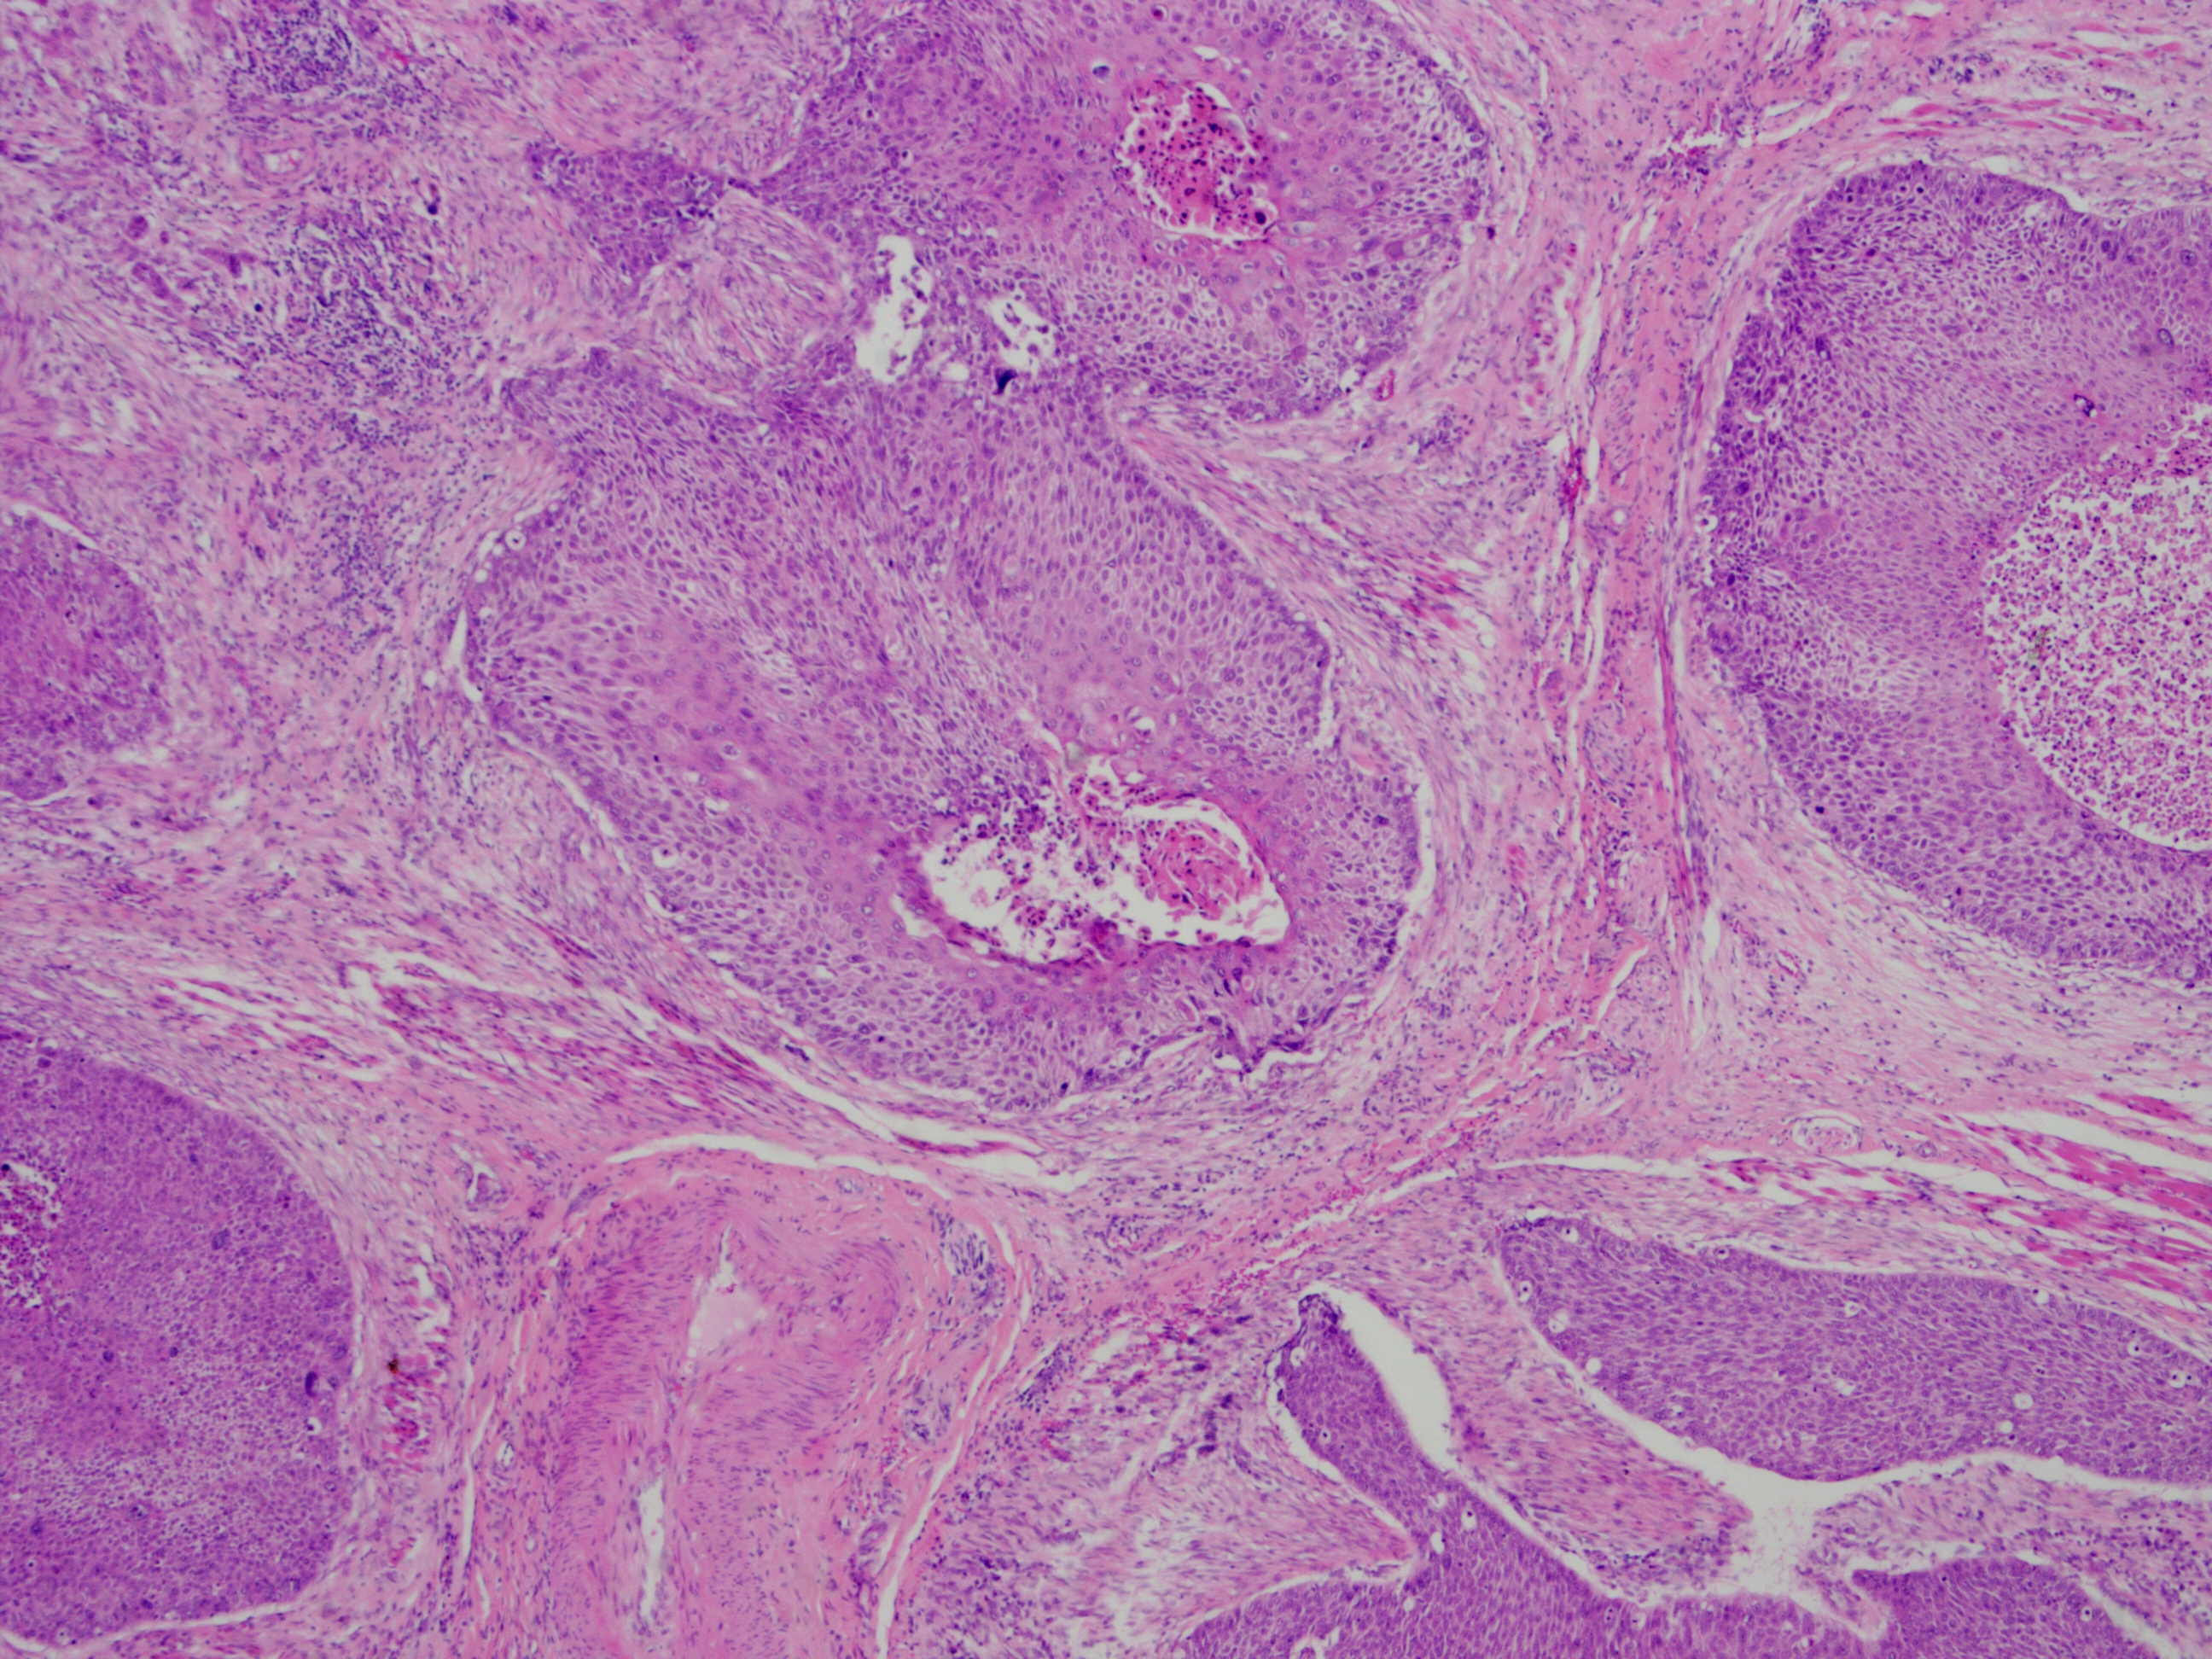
Figure 1. H&E, 4× objective.
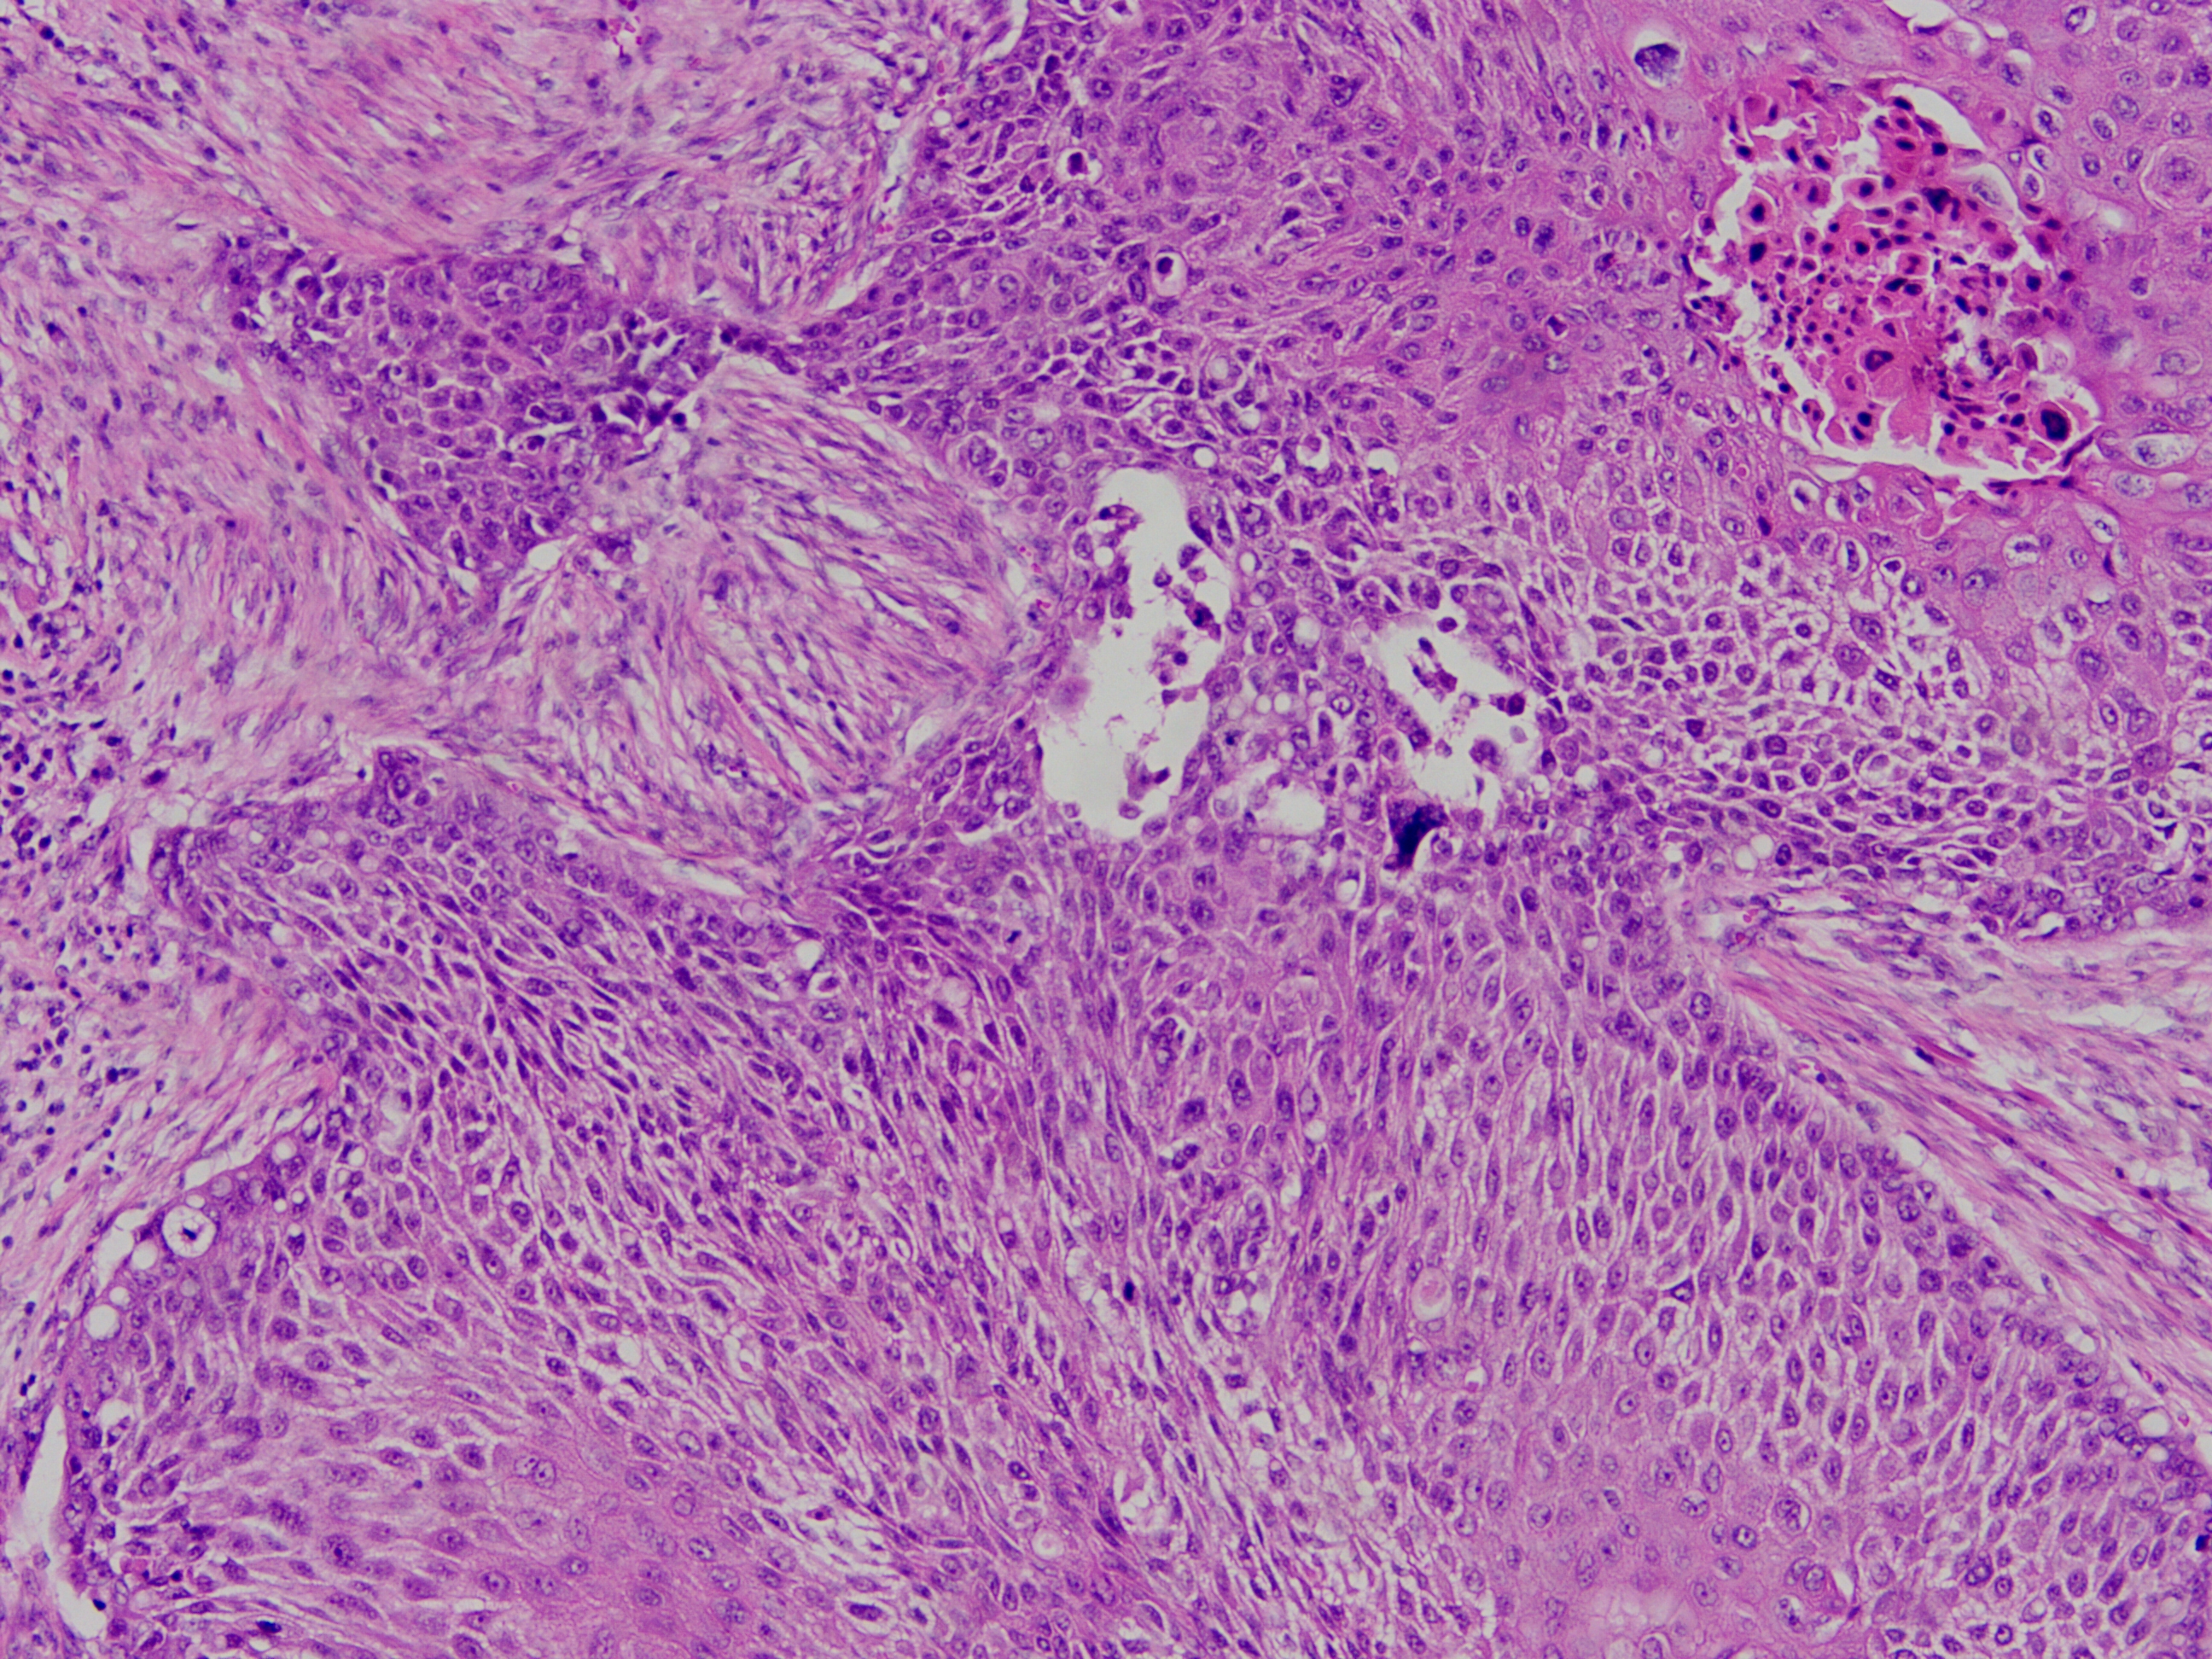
Figure 2. H&E, 10× objective.
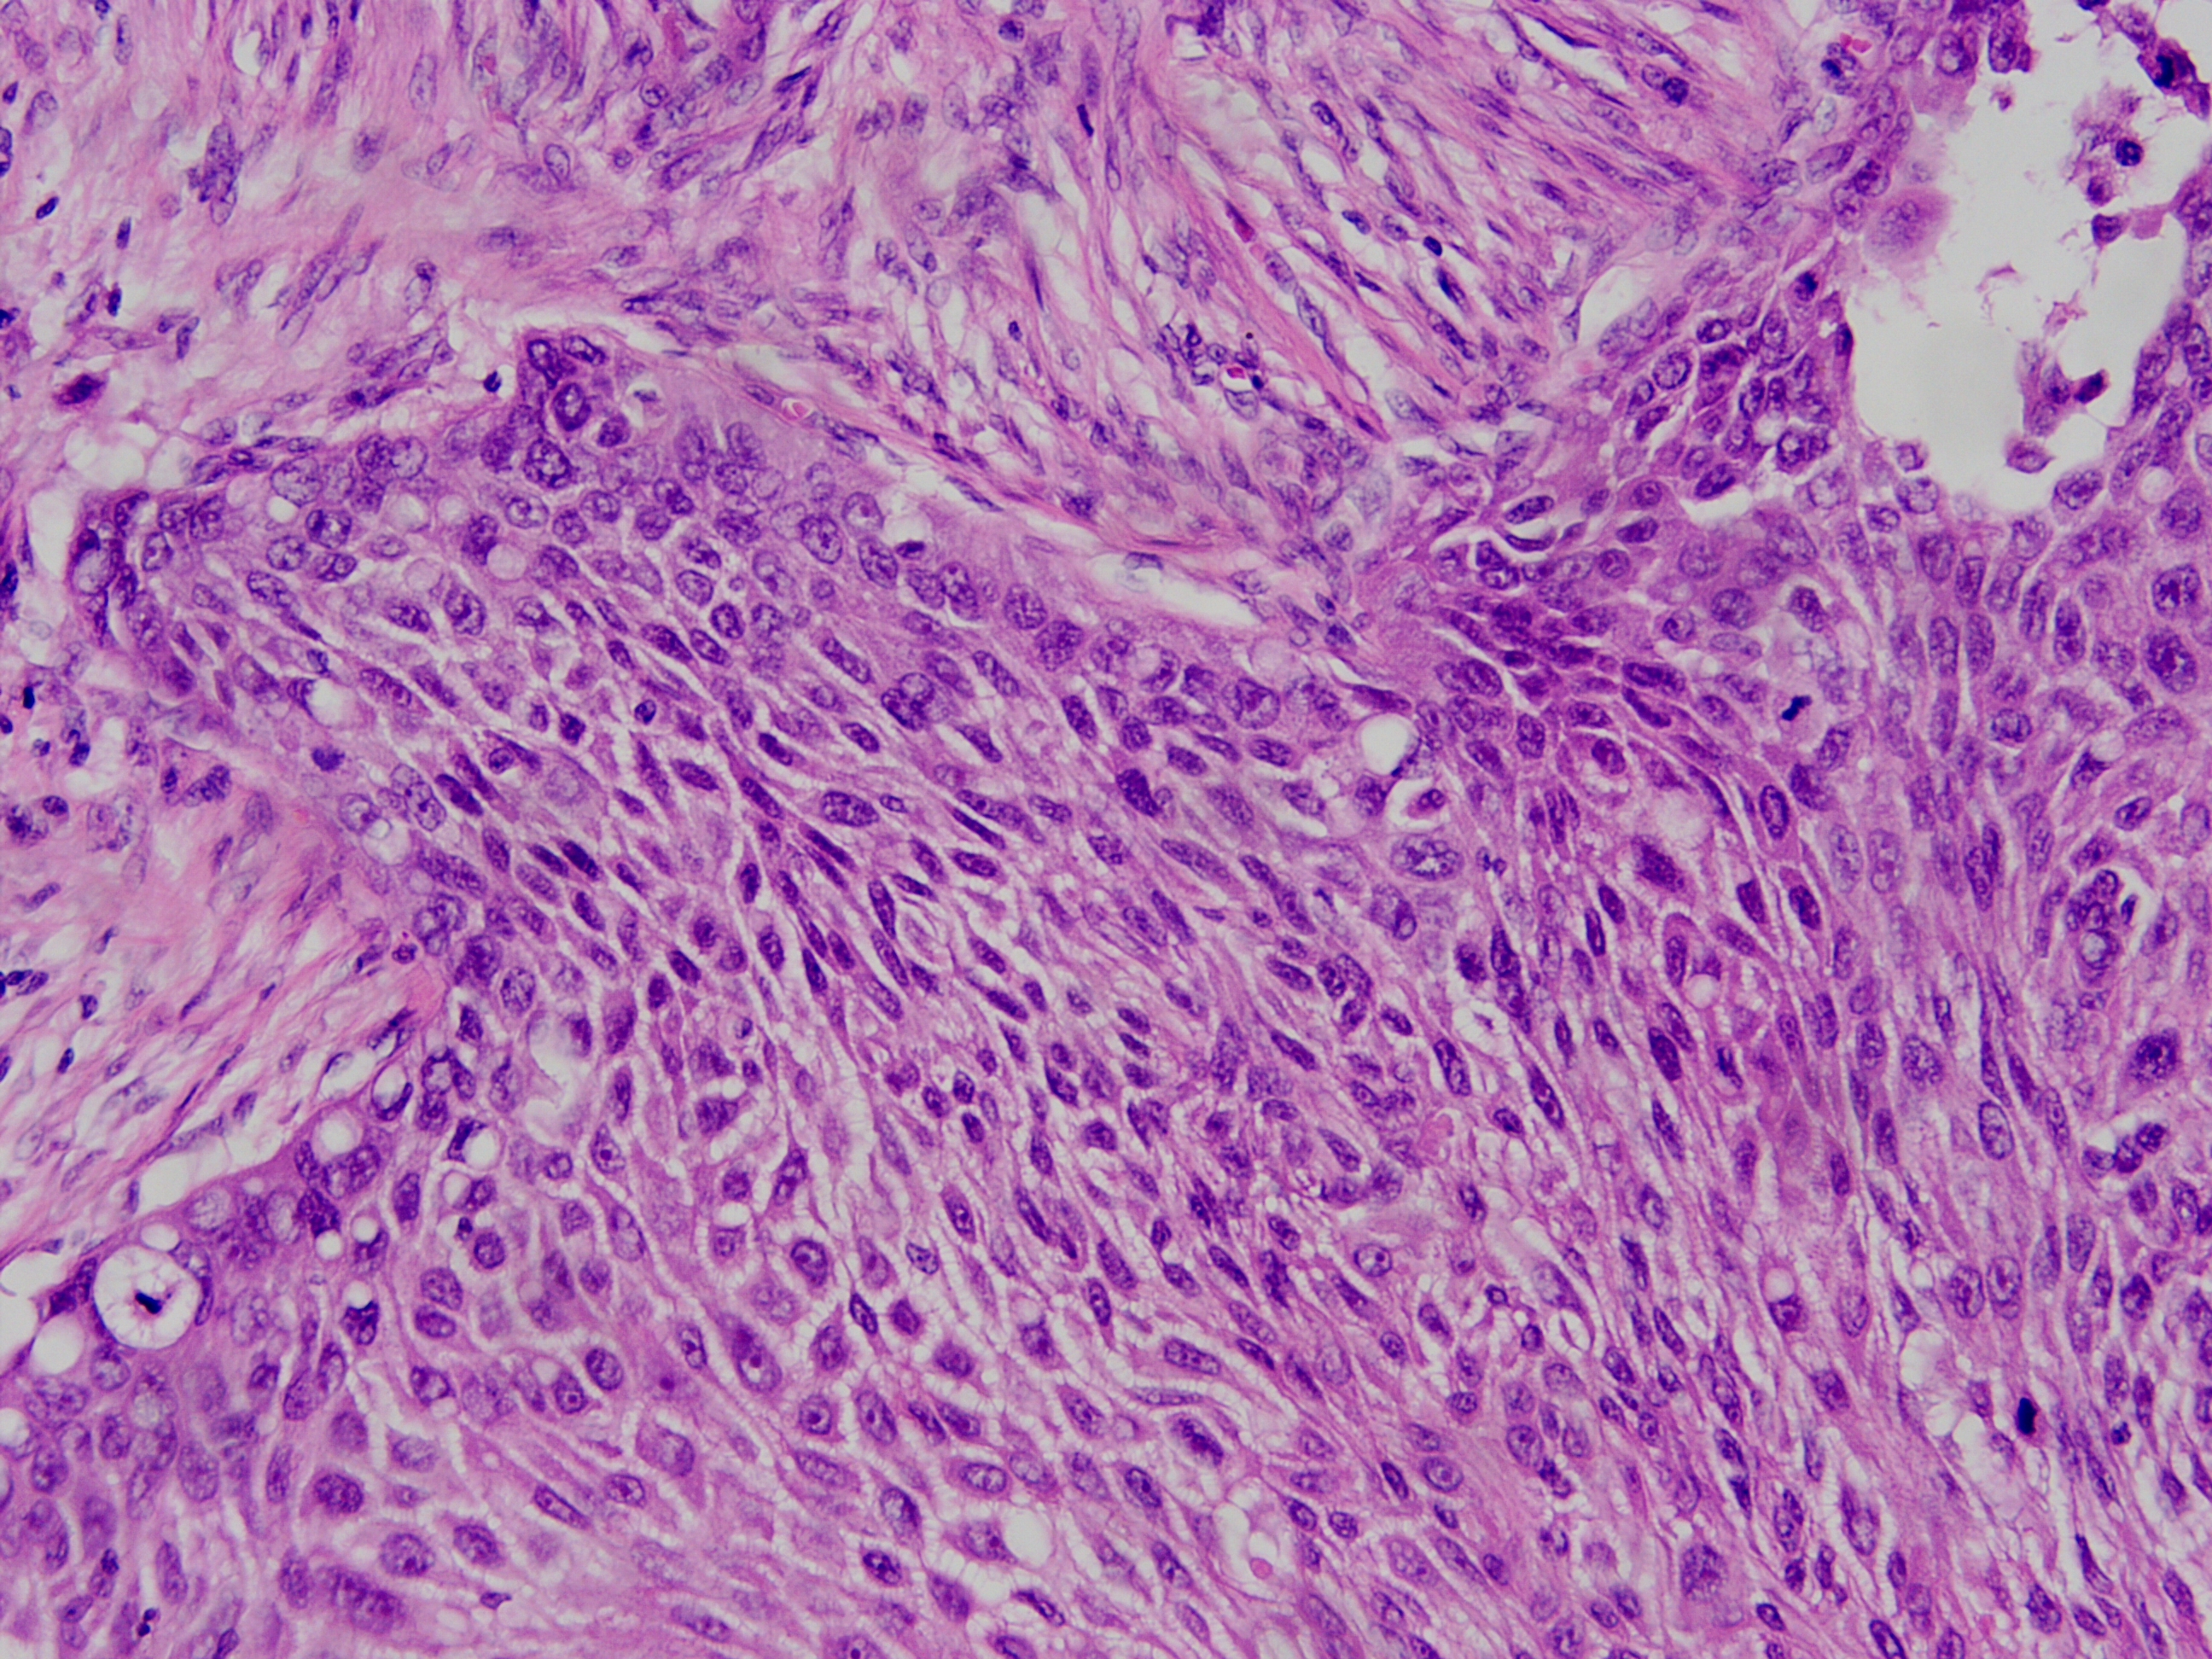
Figure 3. H&E, 20× objective.
Paraffin section from the tongue, H&E: three views of one area from the central part of the tumor.
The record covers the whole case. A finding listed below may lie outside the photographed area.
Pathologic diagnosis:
Poorly differentiated squamous cell carcinoma of the tongue.
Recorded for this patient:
Recorded findings include vascular invasion and lymph node metastasis. No evidence of perineural invasion is recorded. The surgical margin was negative.